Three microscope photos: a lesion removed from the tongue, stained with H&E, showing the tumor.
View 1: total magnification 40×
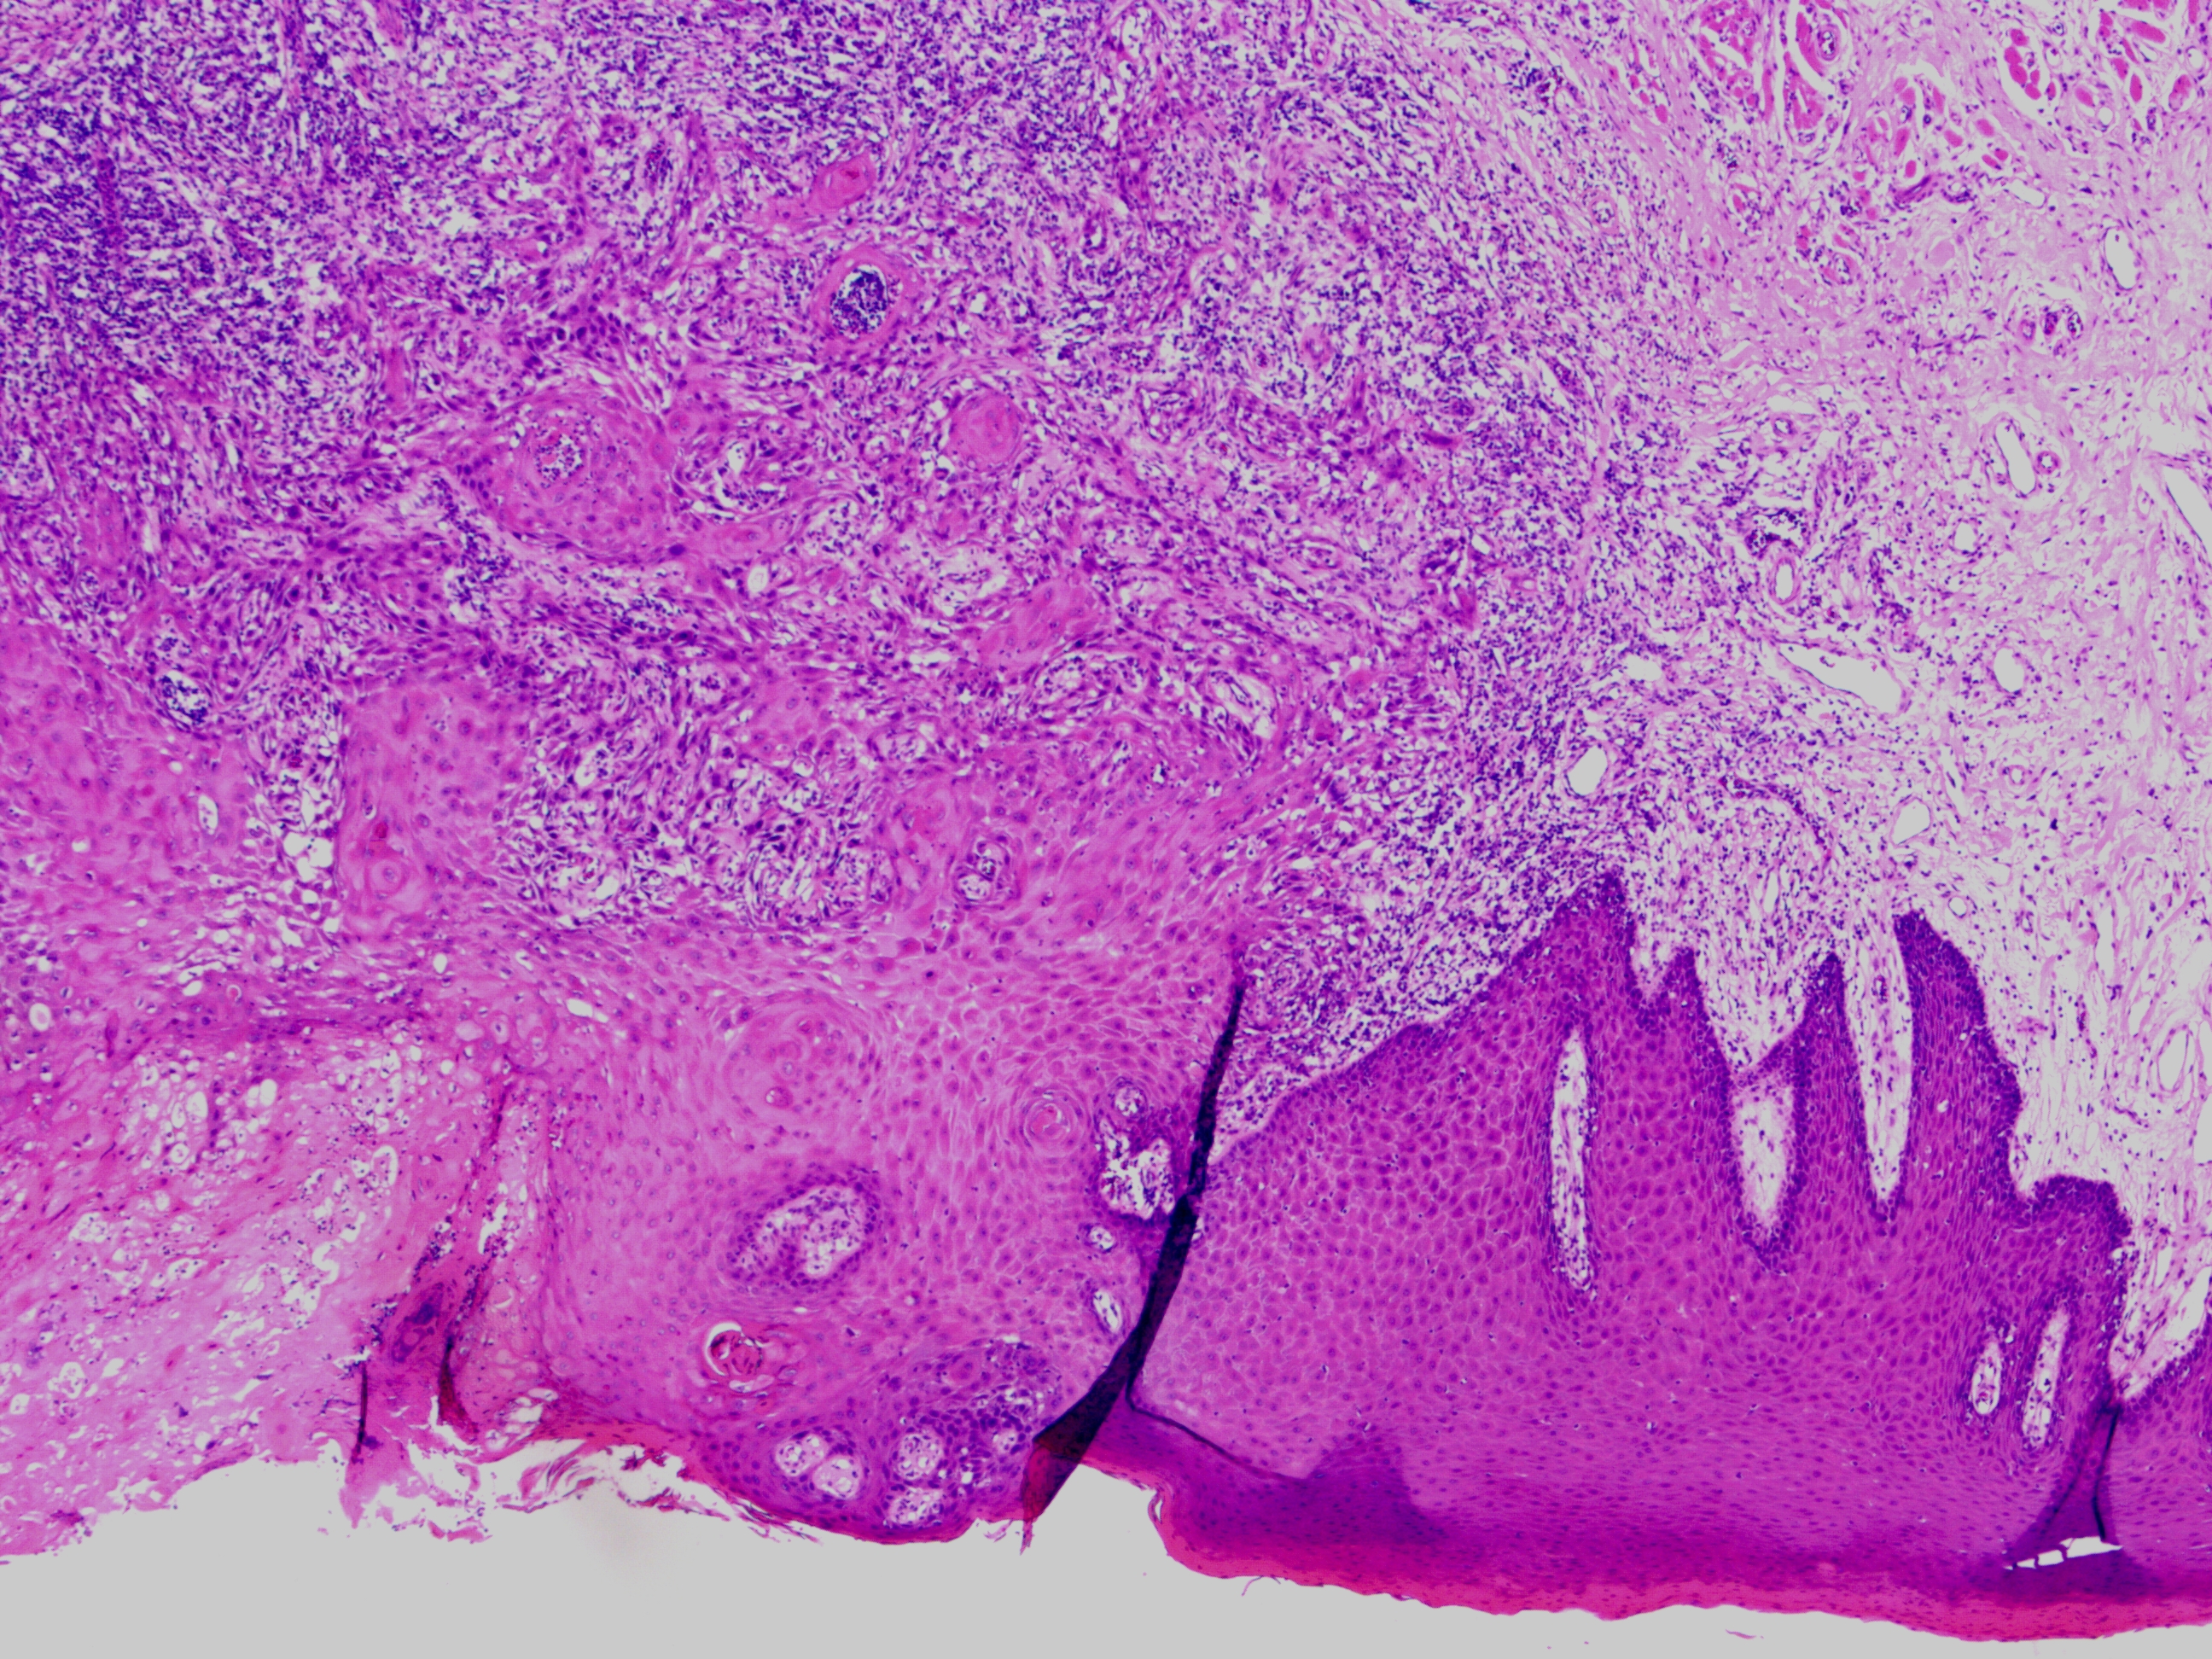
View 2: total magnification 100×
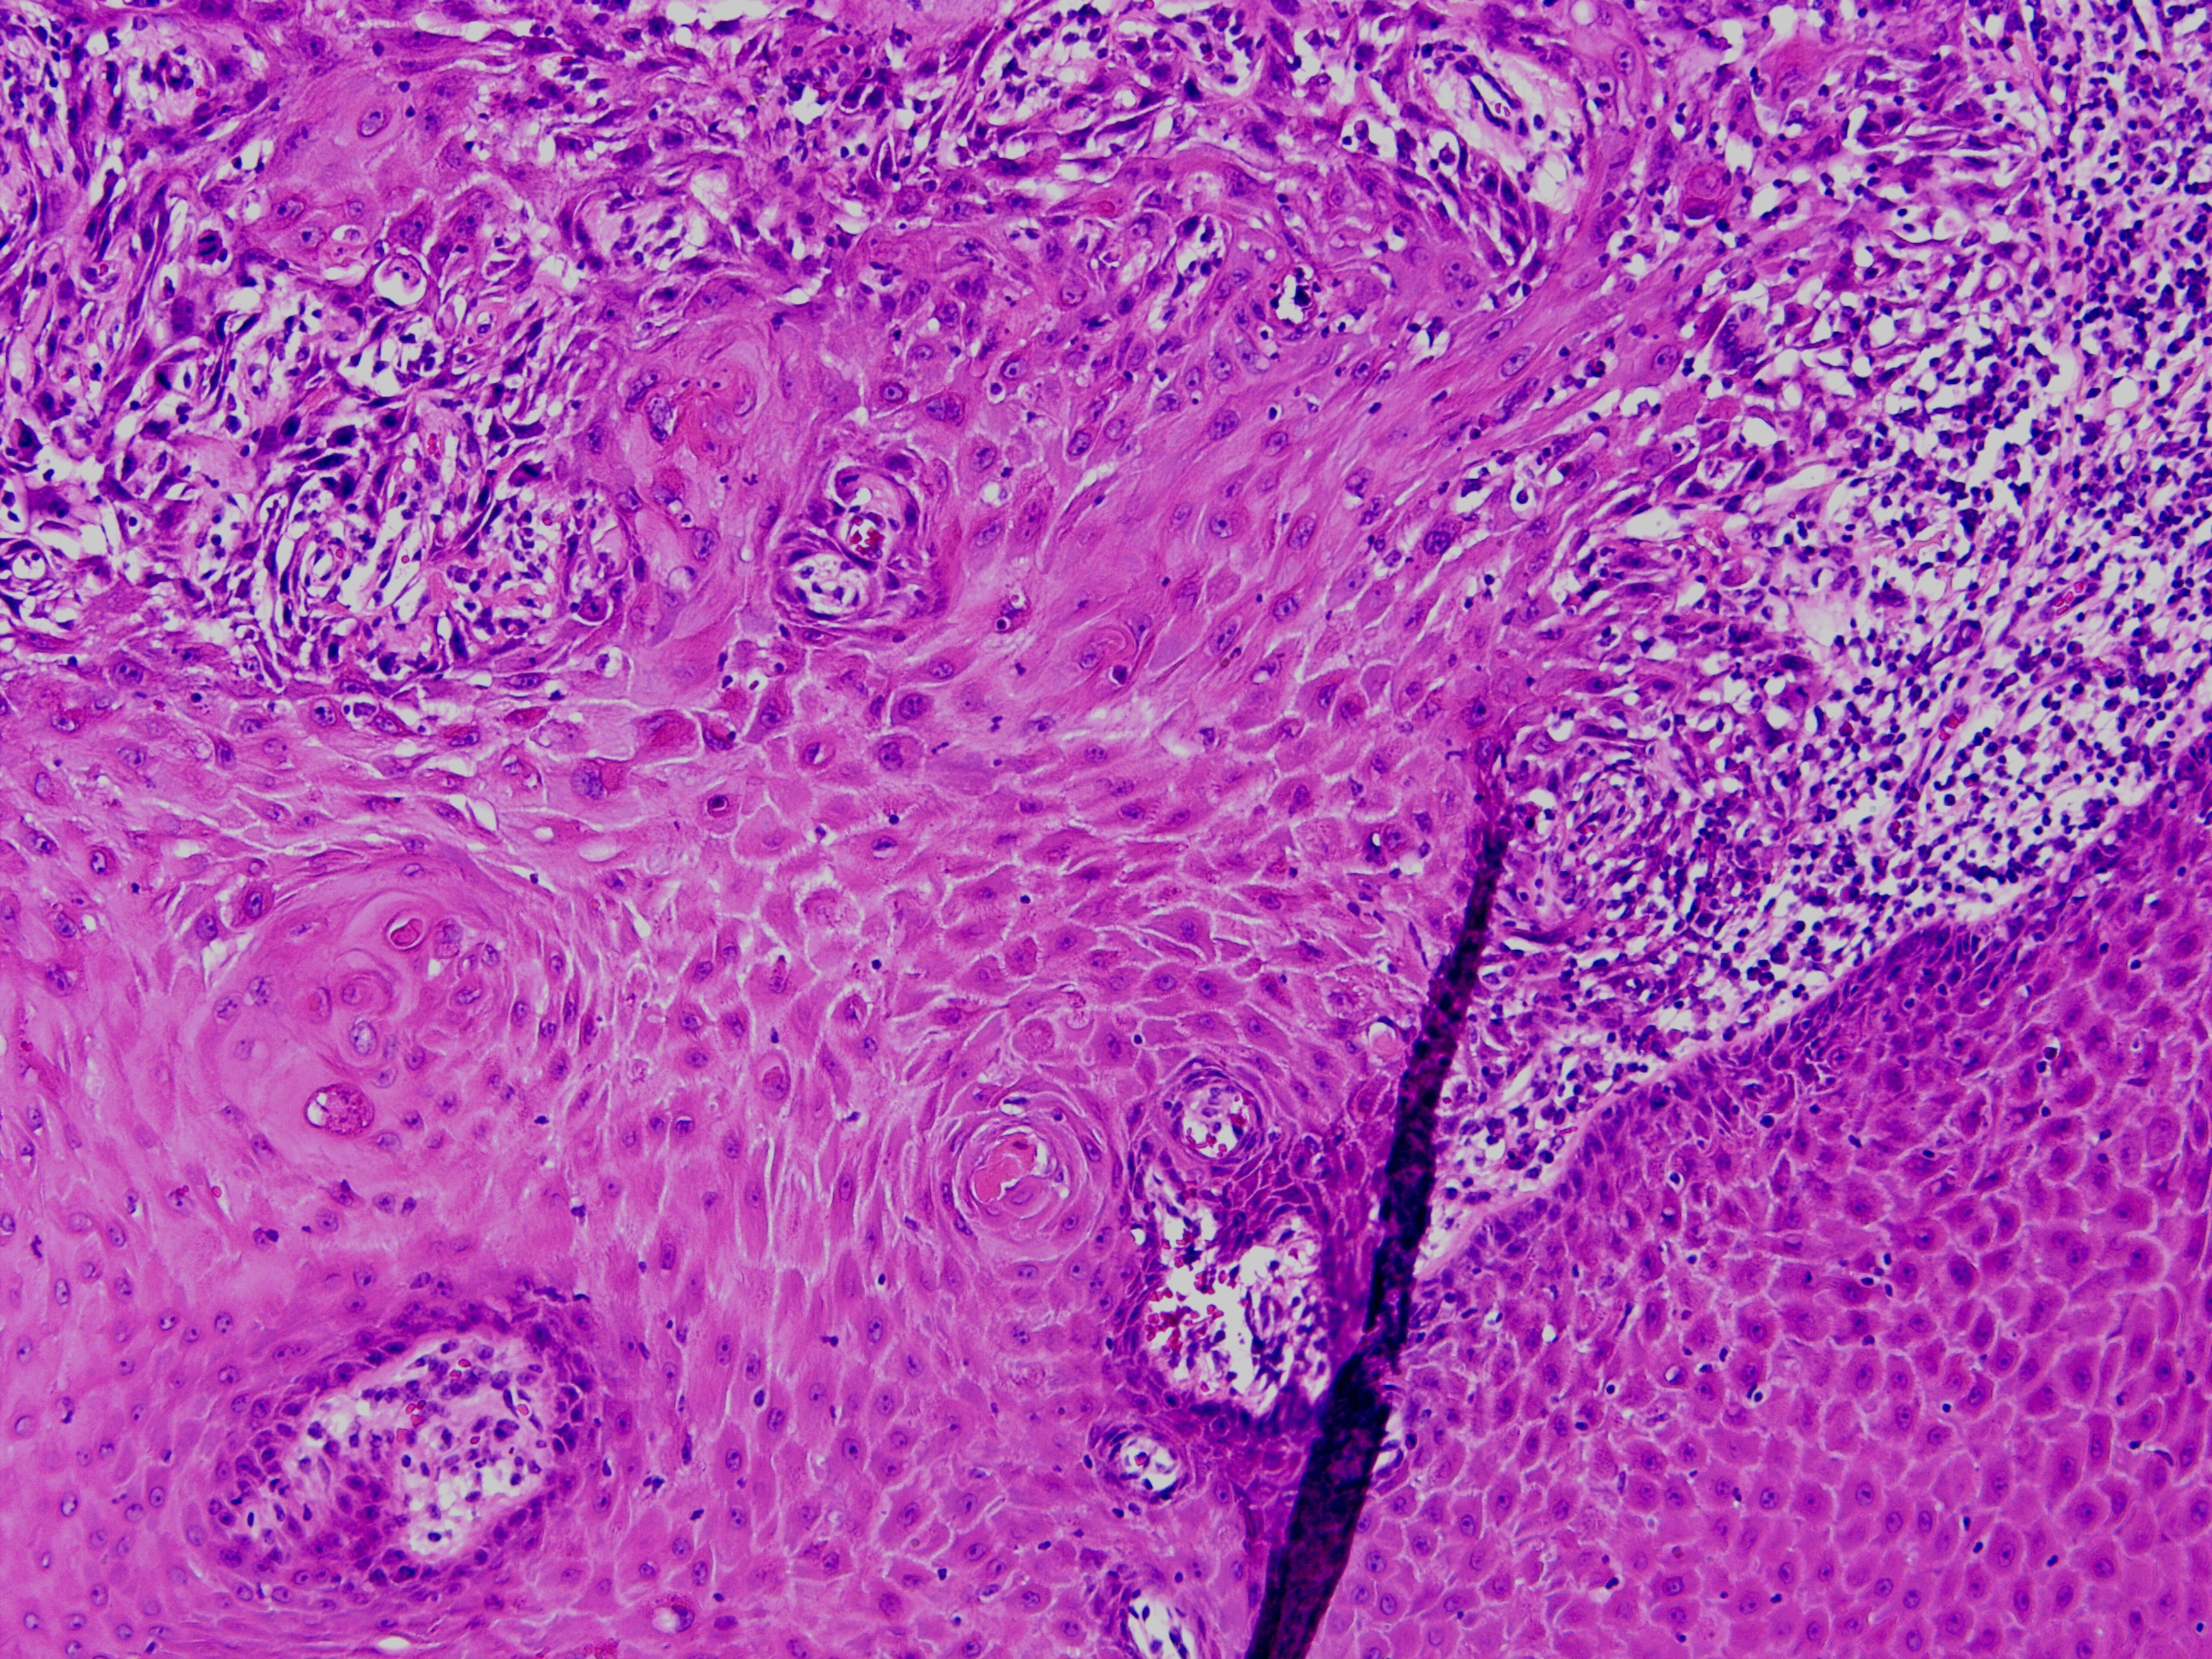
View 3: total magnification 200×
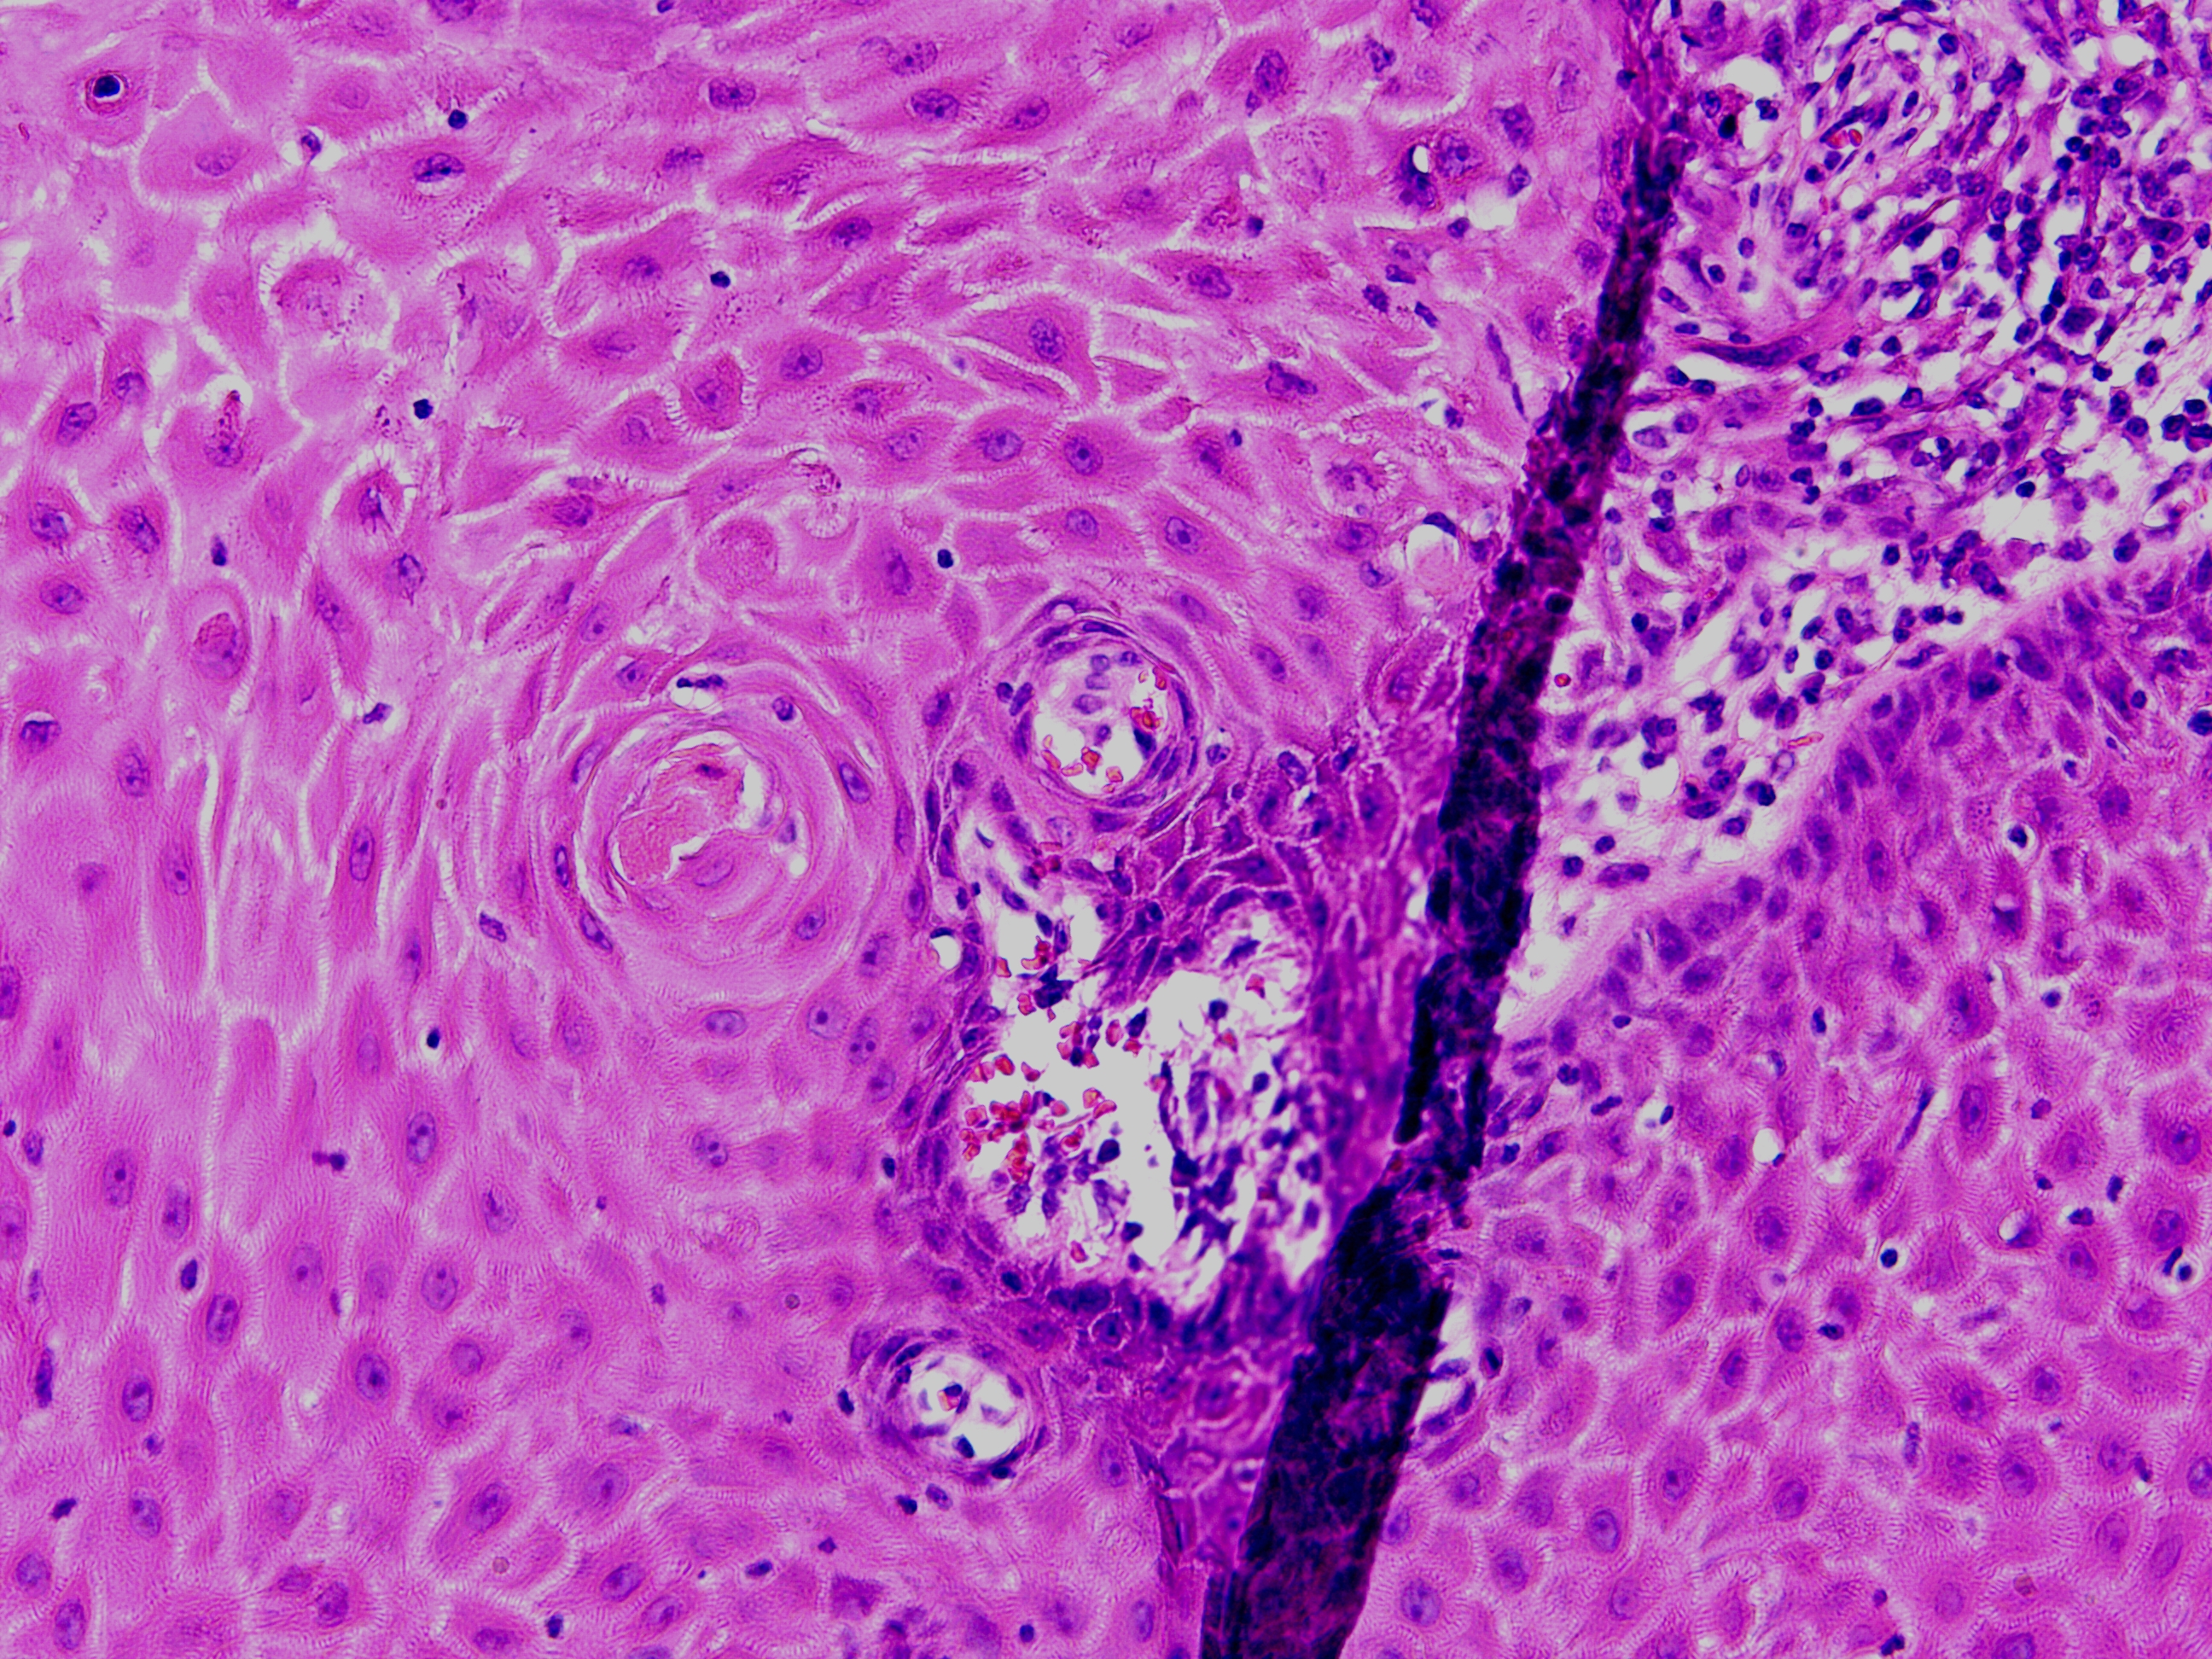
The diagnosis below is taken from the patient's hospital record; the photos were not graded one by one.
Diagnosis: squamous cell carcinoma
Tumor differentiation: moderately differentiated